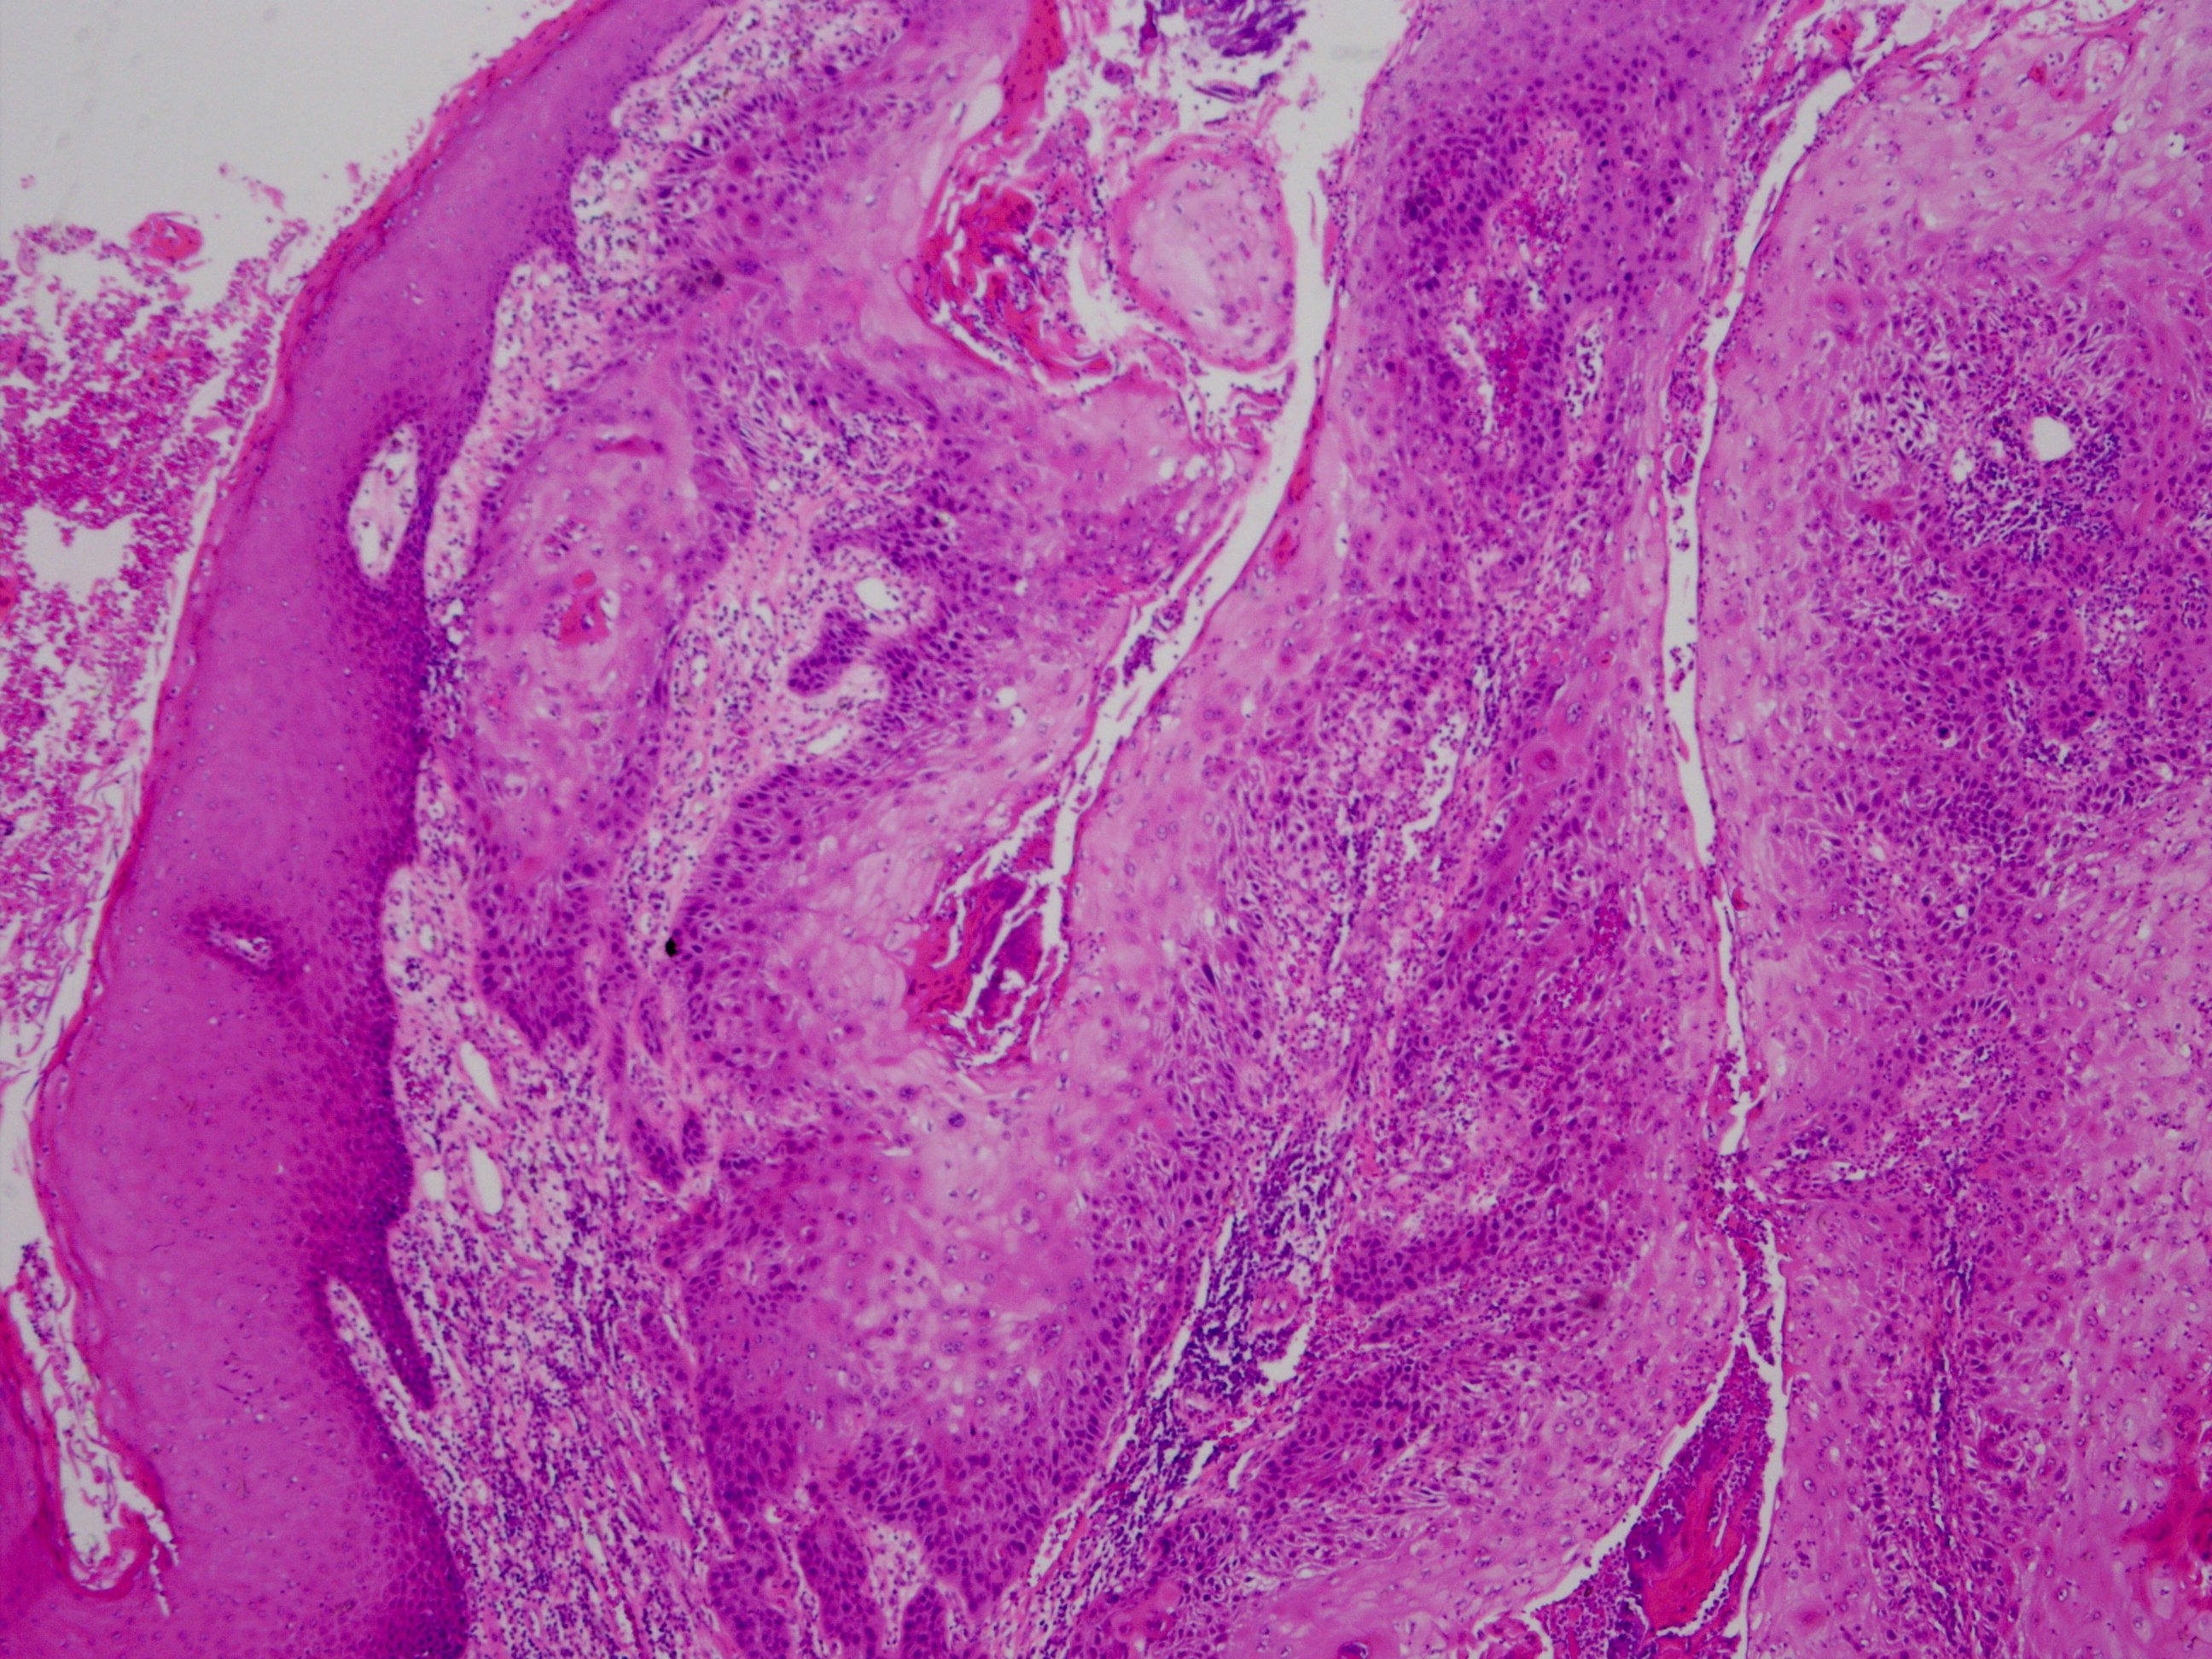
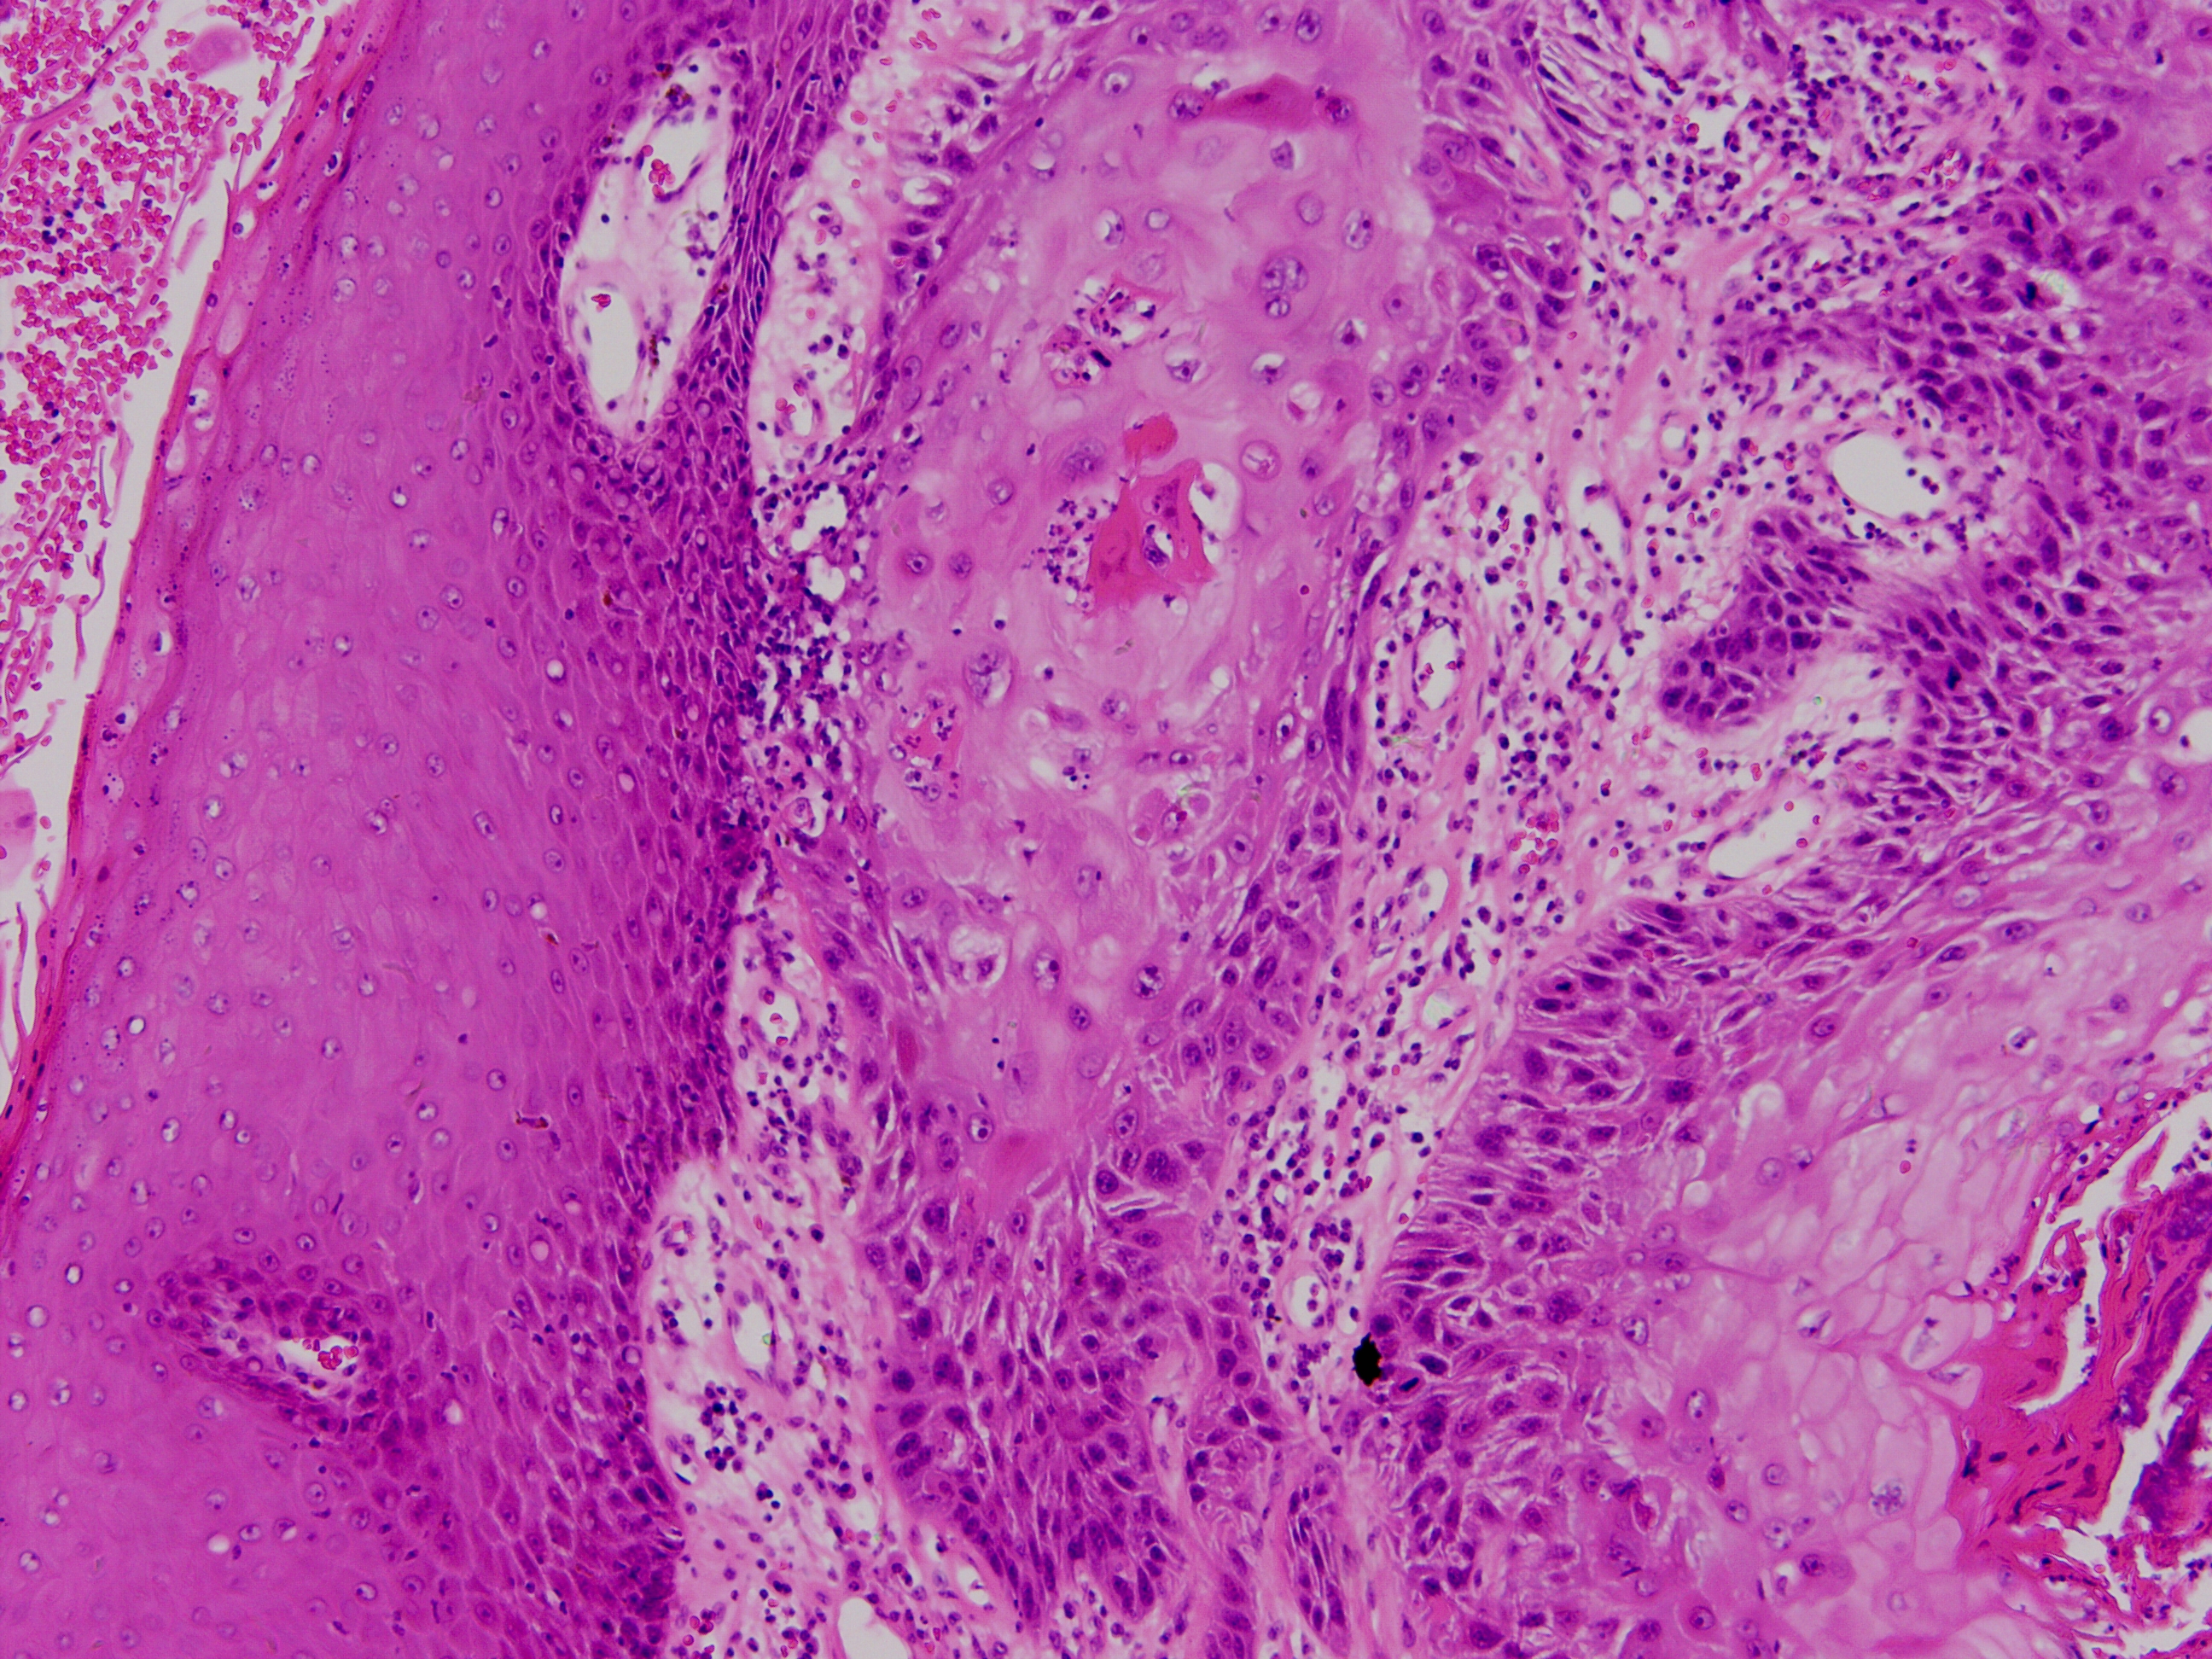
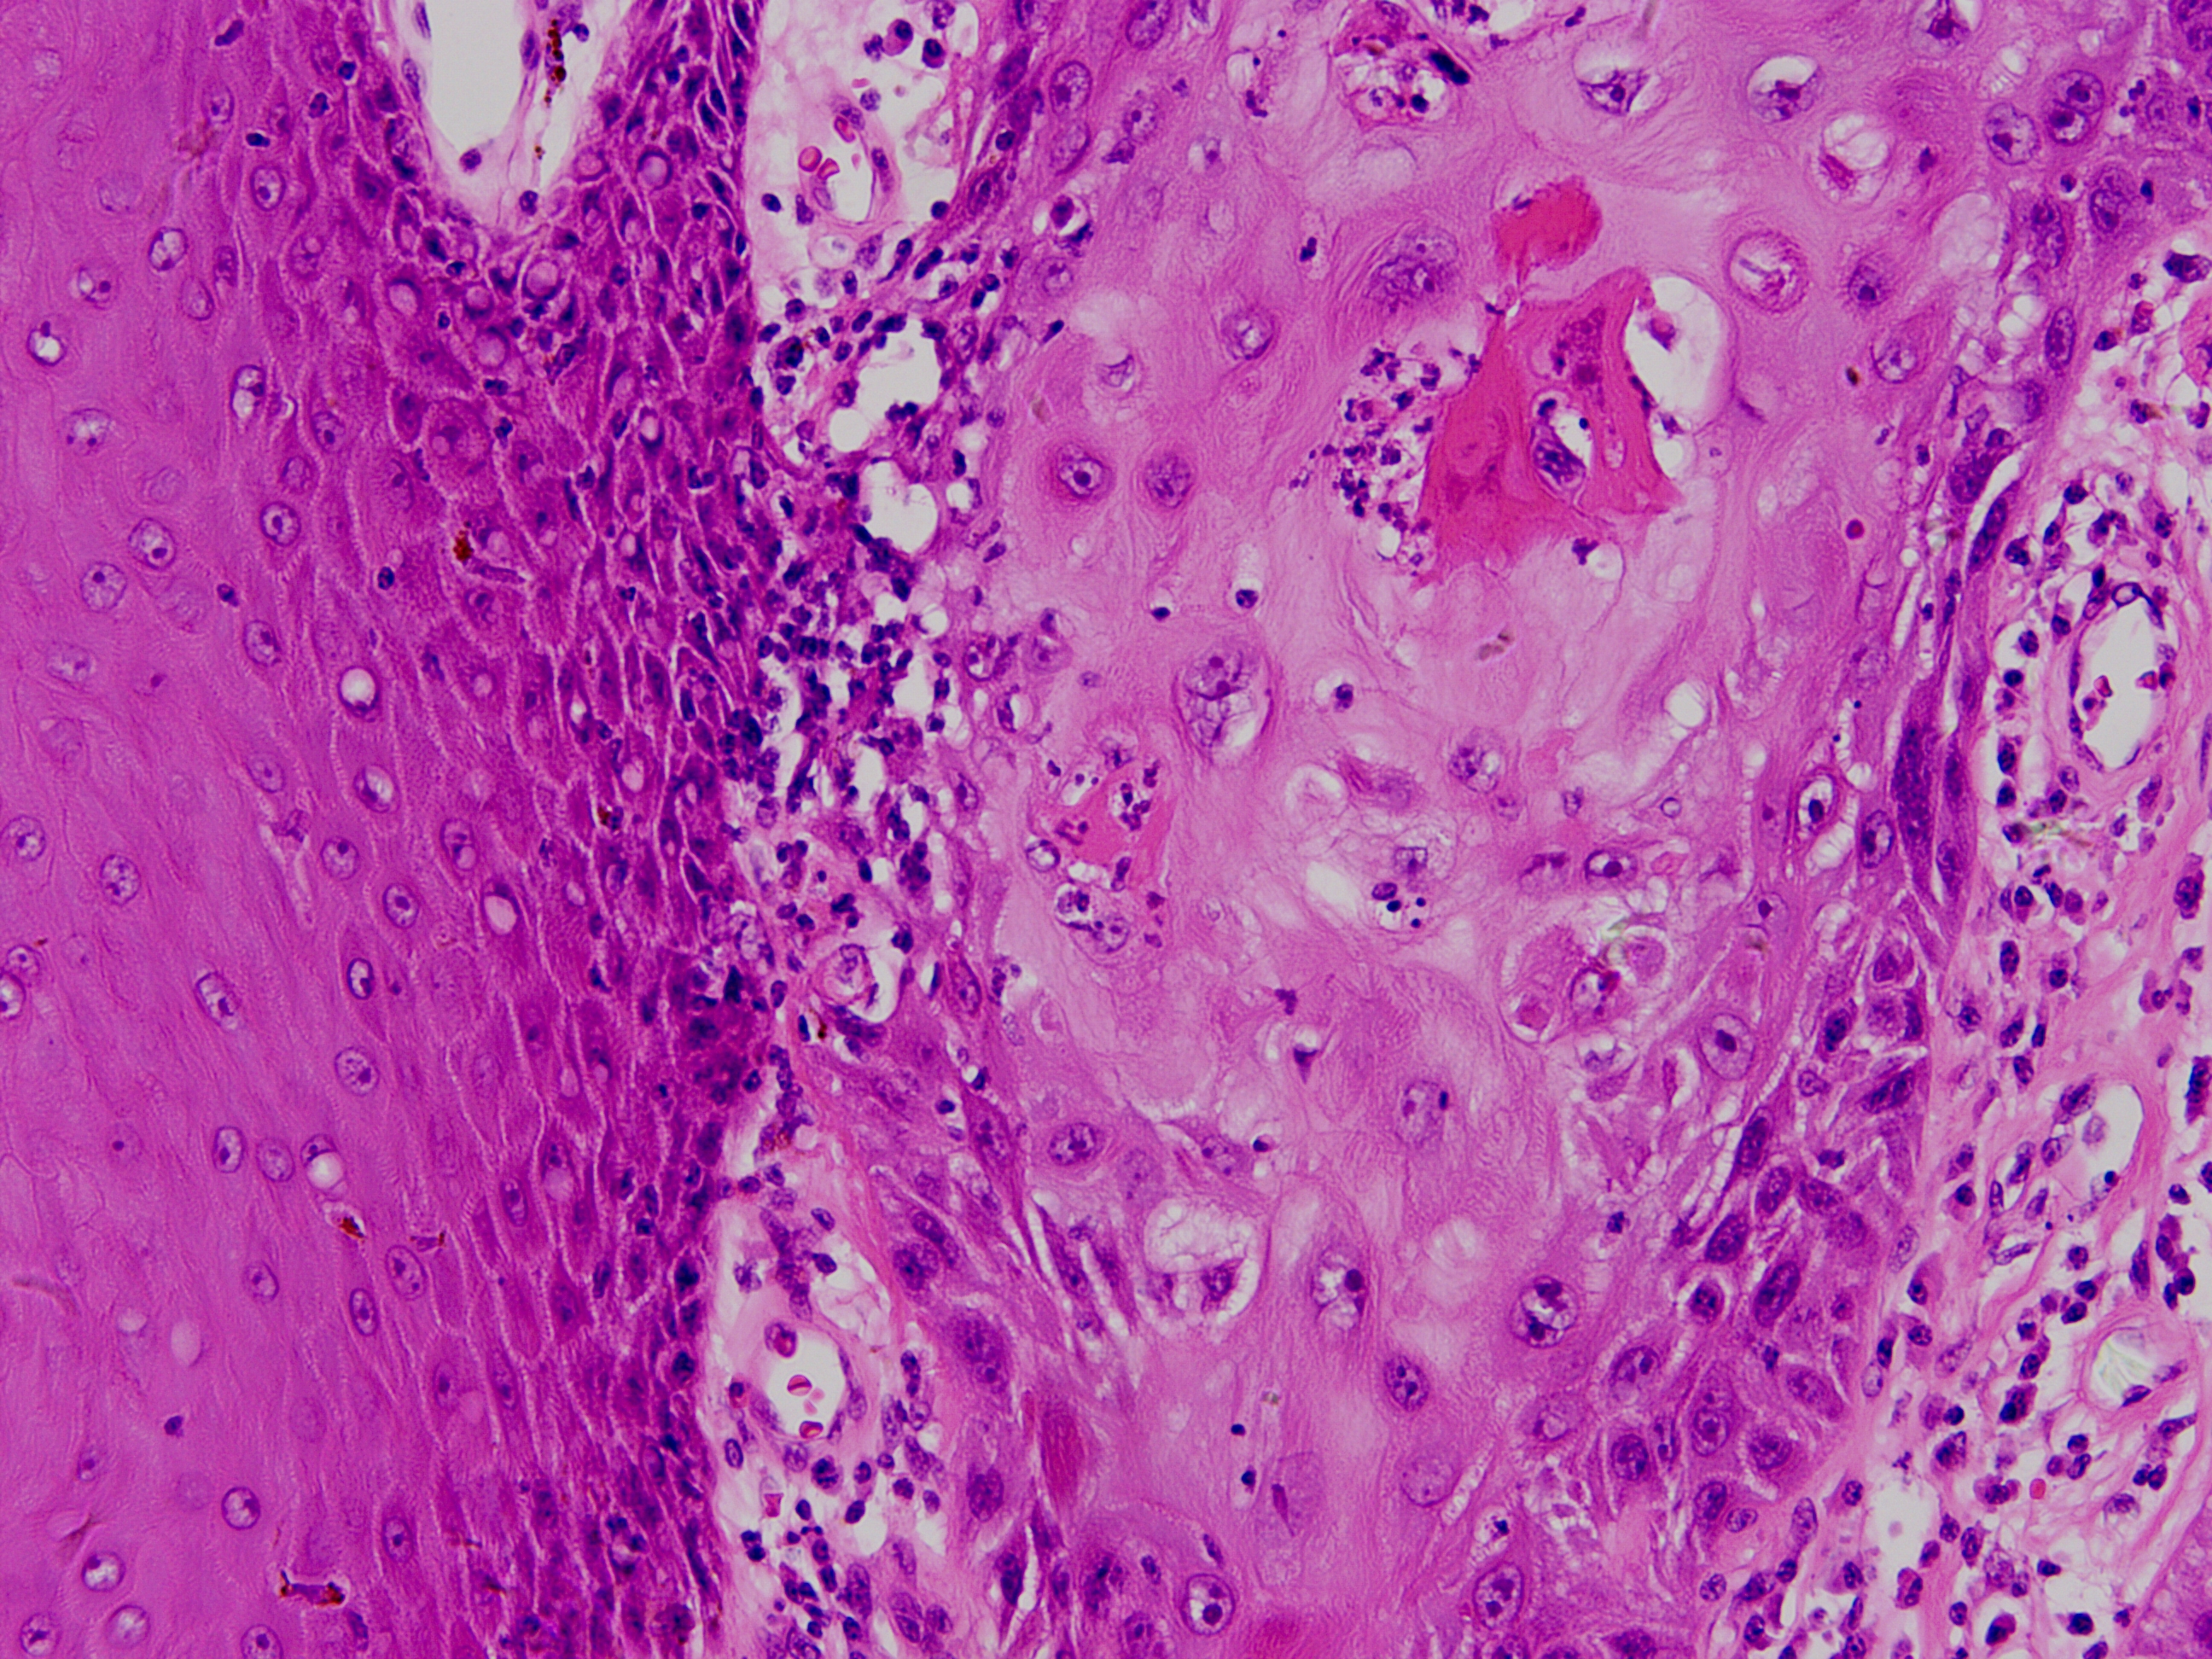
H&E section from the gingiva or jaw showing the tumor at original magnifications of x40, x100 and x200, in that order.
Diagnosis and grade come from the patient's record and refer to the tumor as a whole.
The tumor was diagnosed as moderately differentiated squamous cell carcinoma (G2).